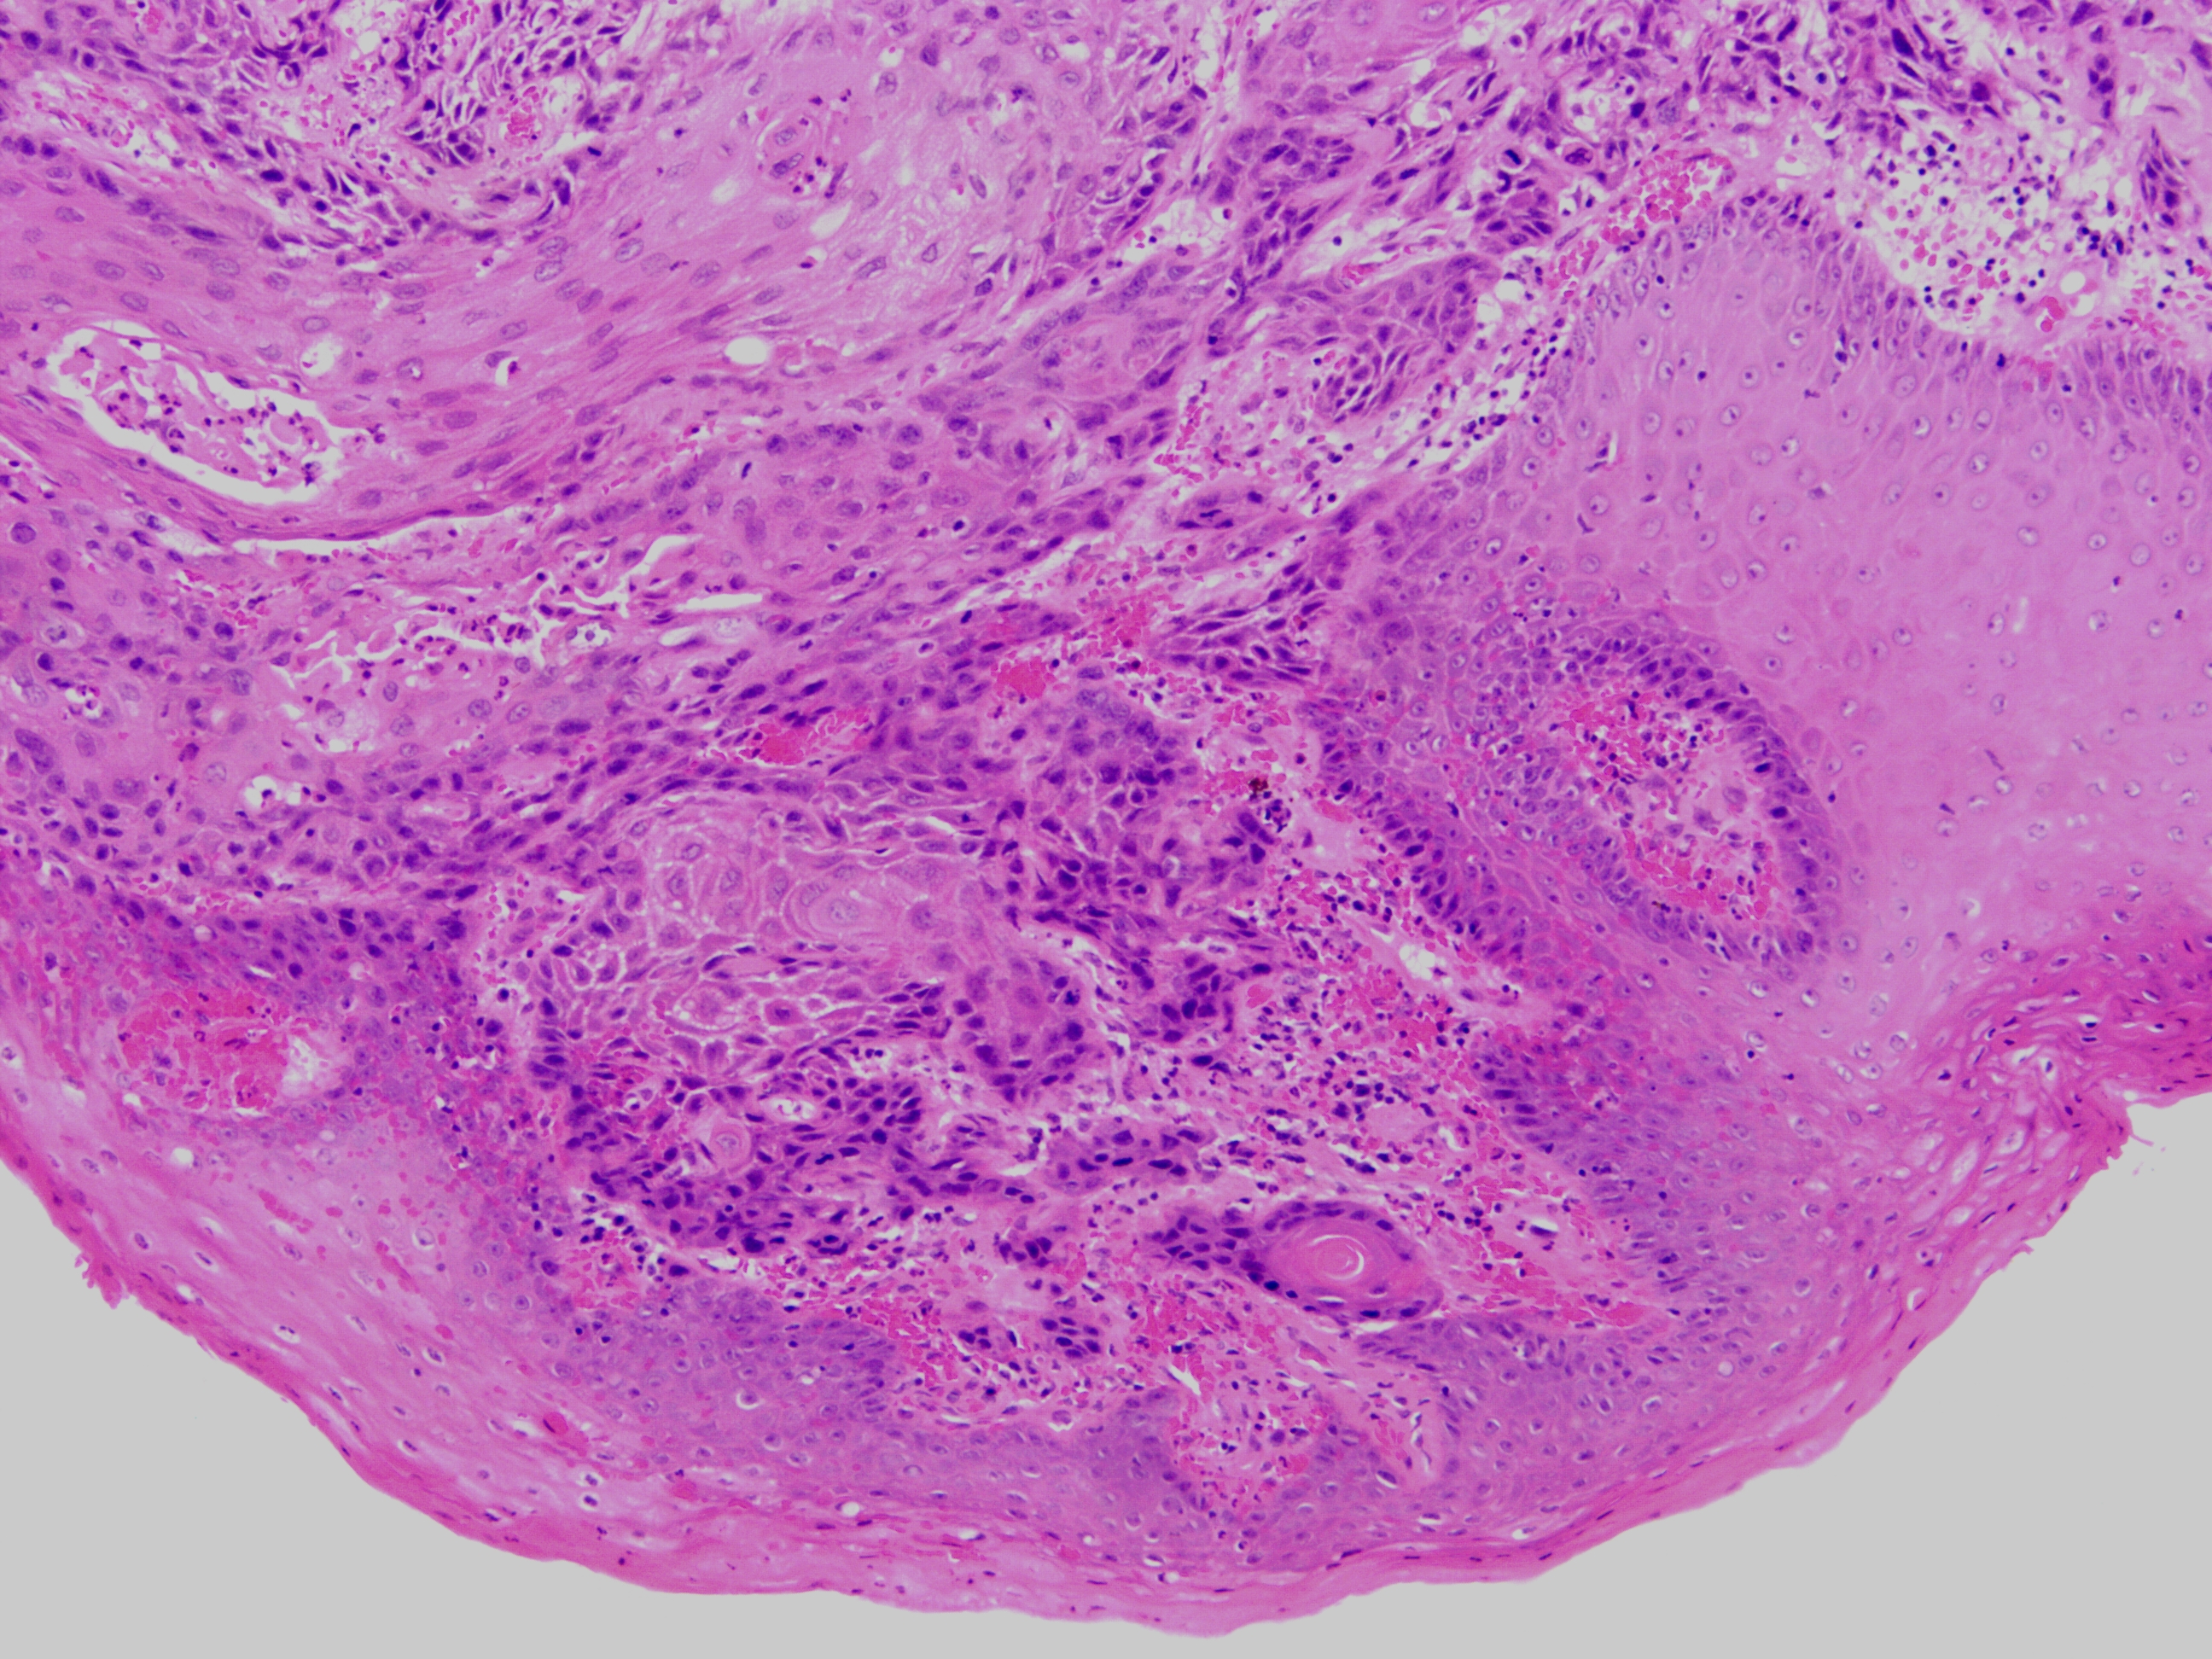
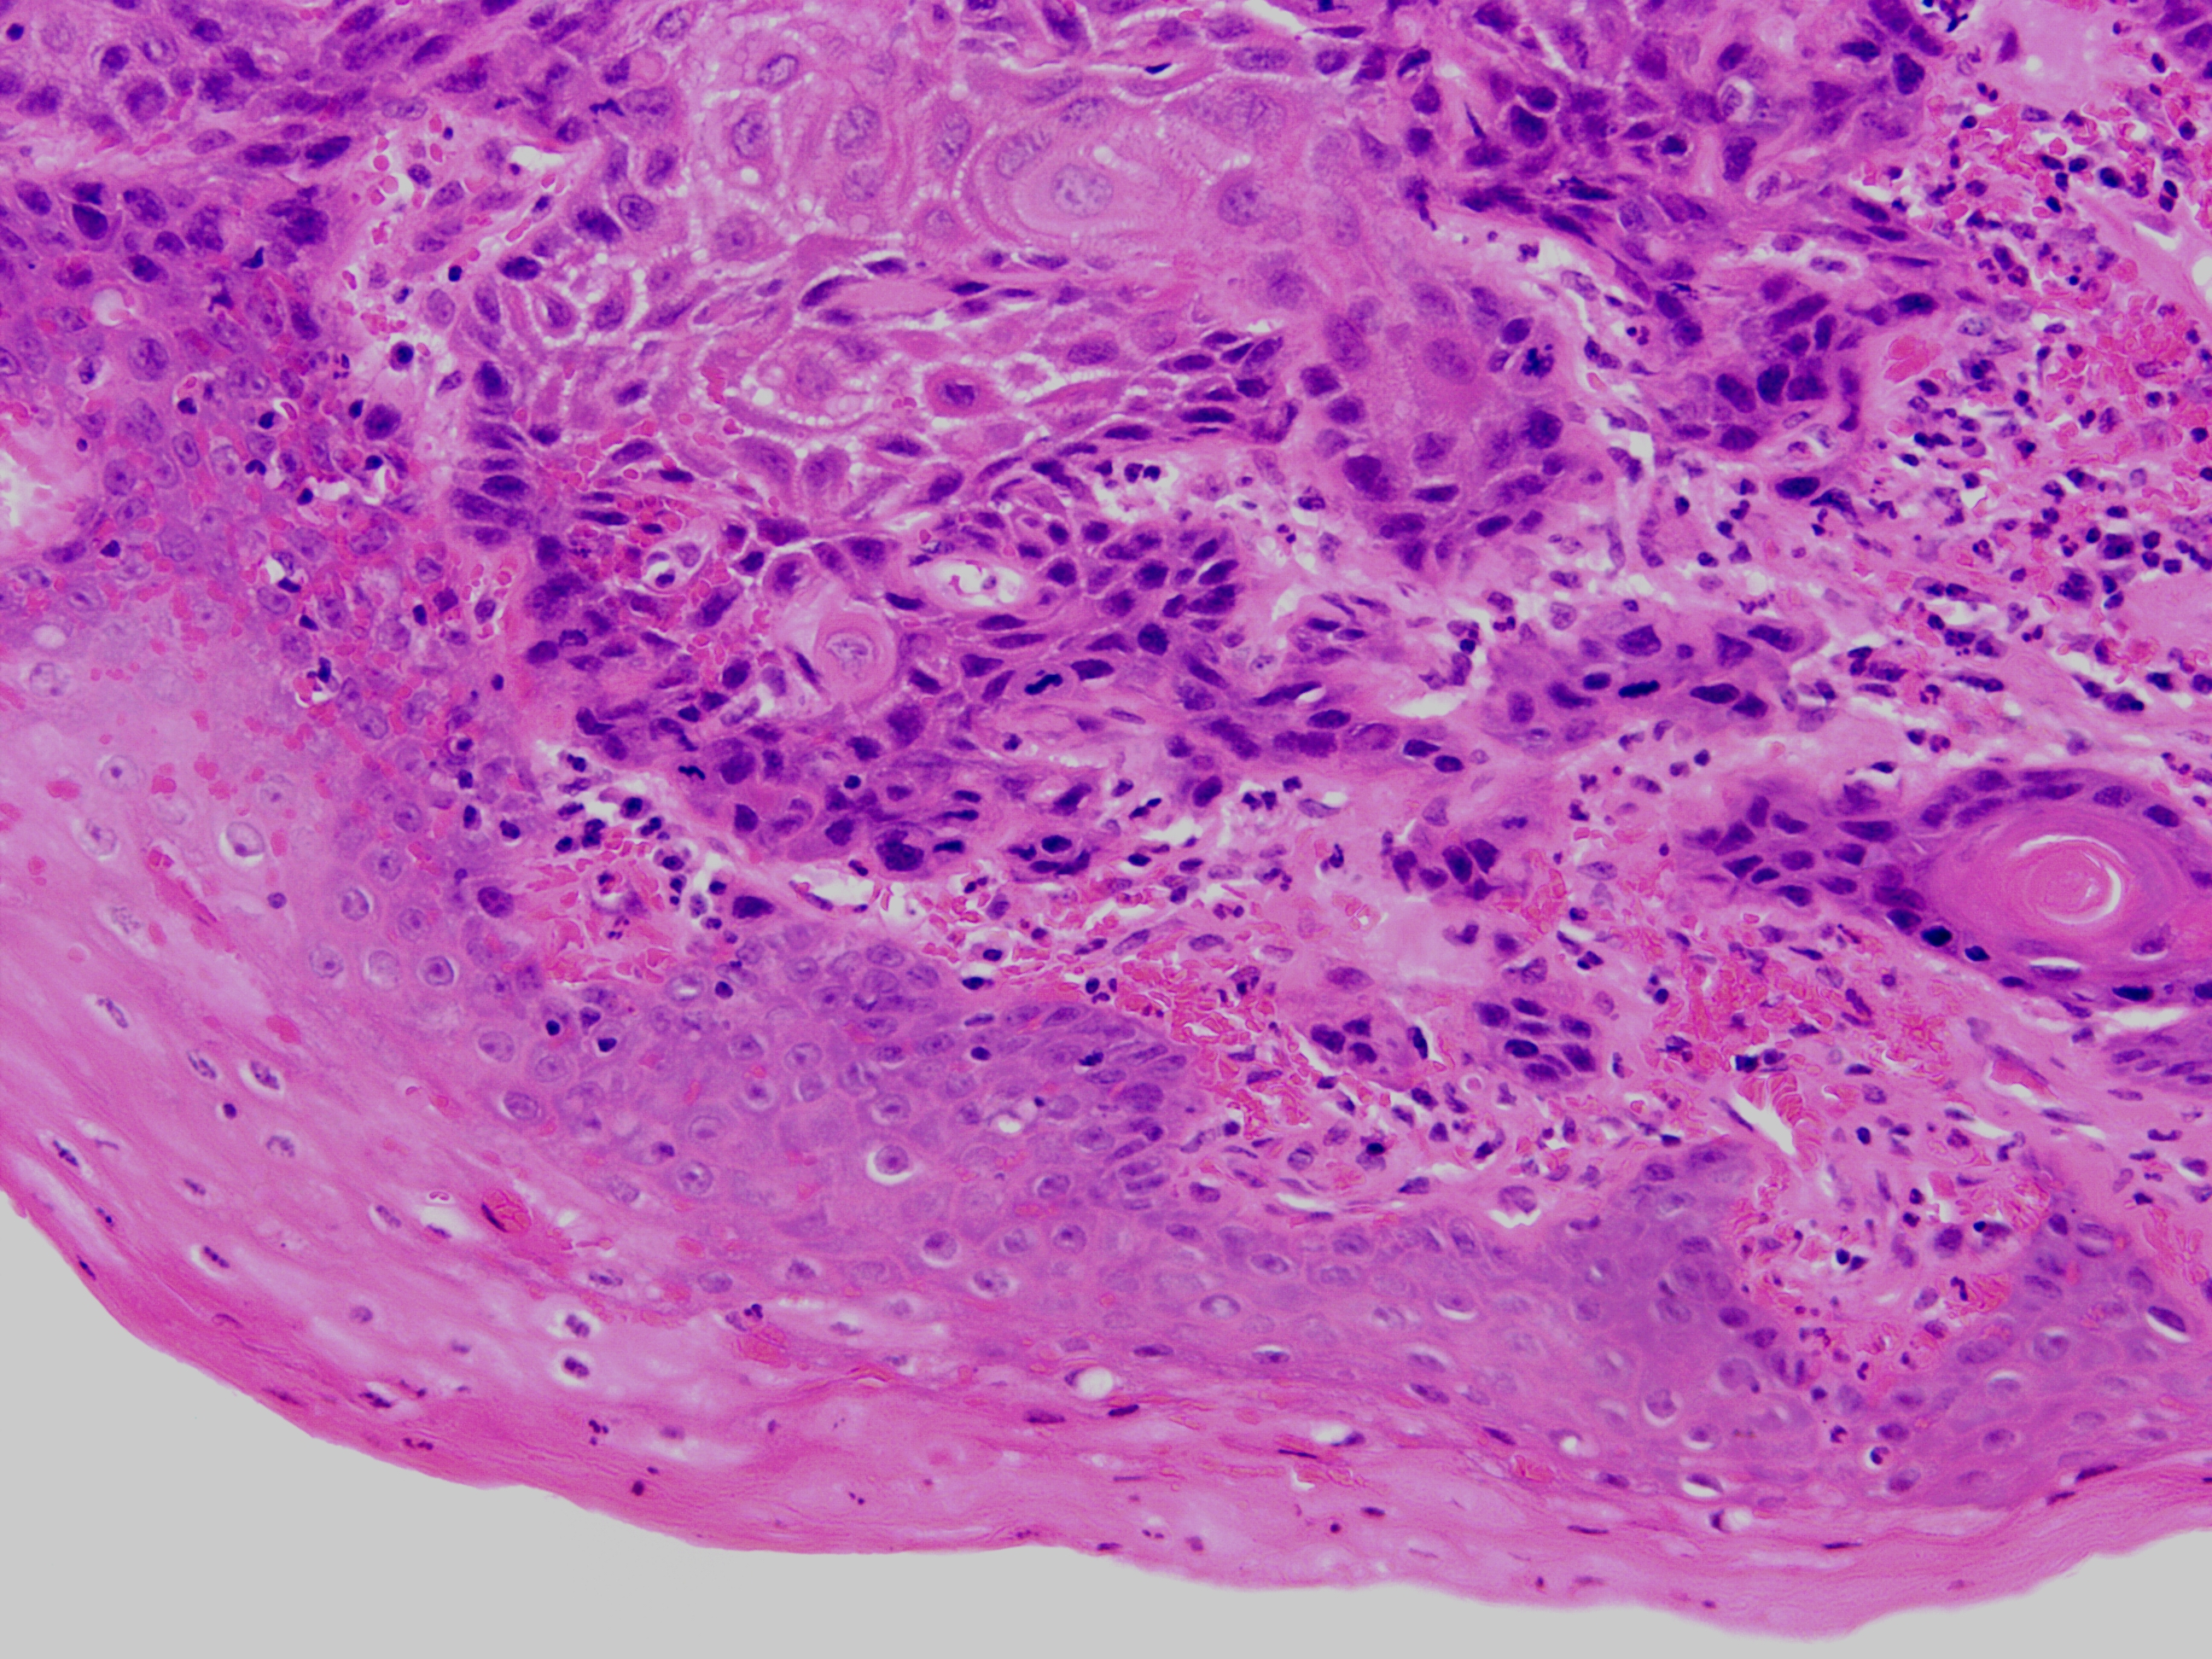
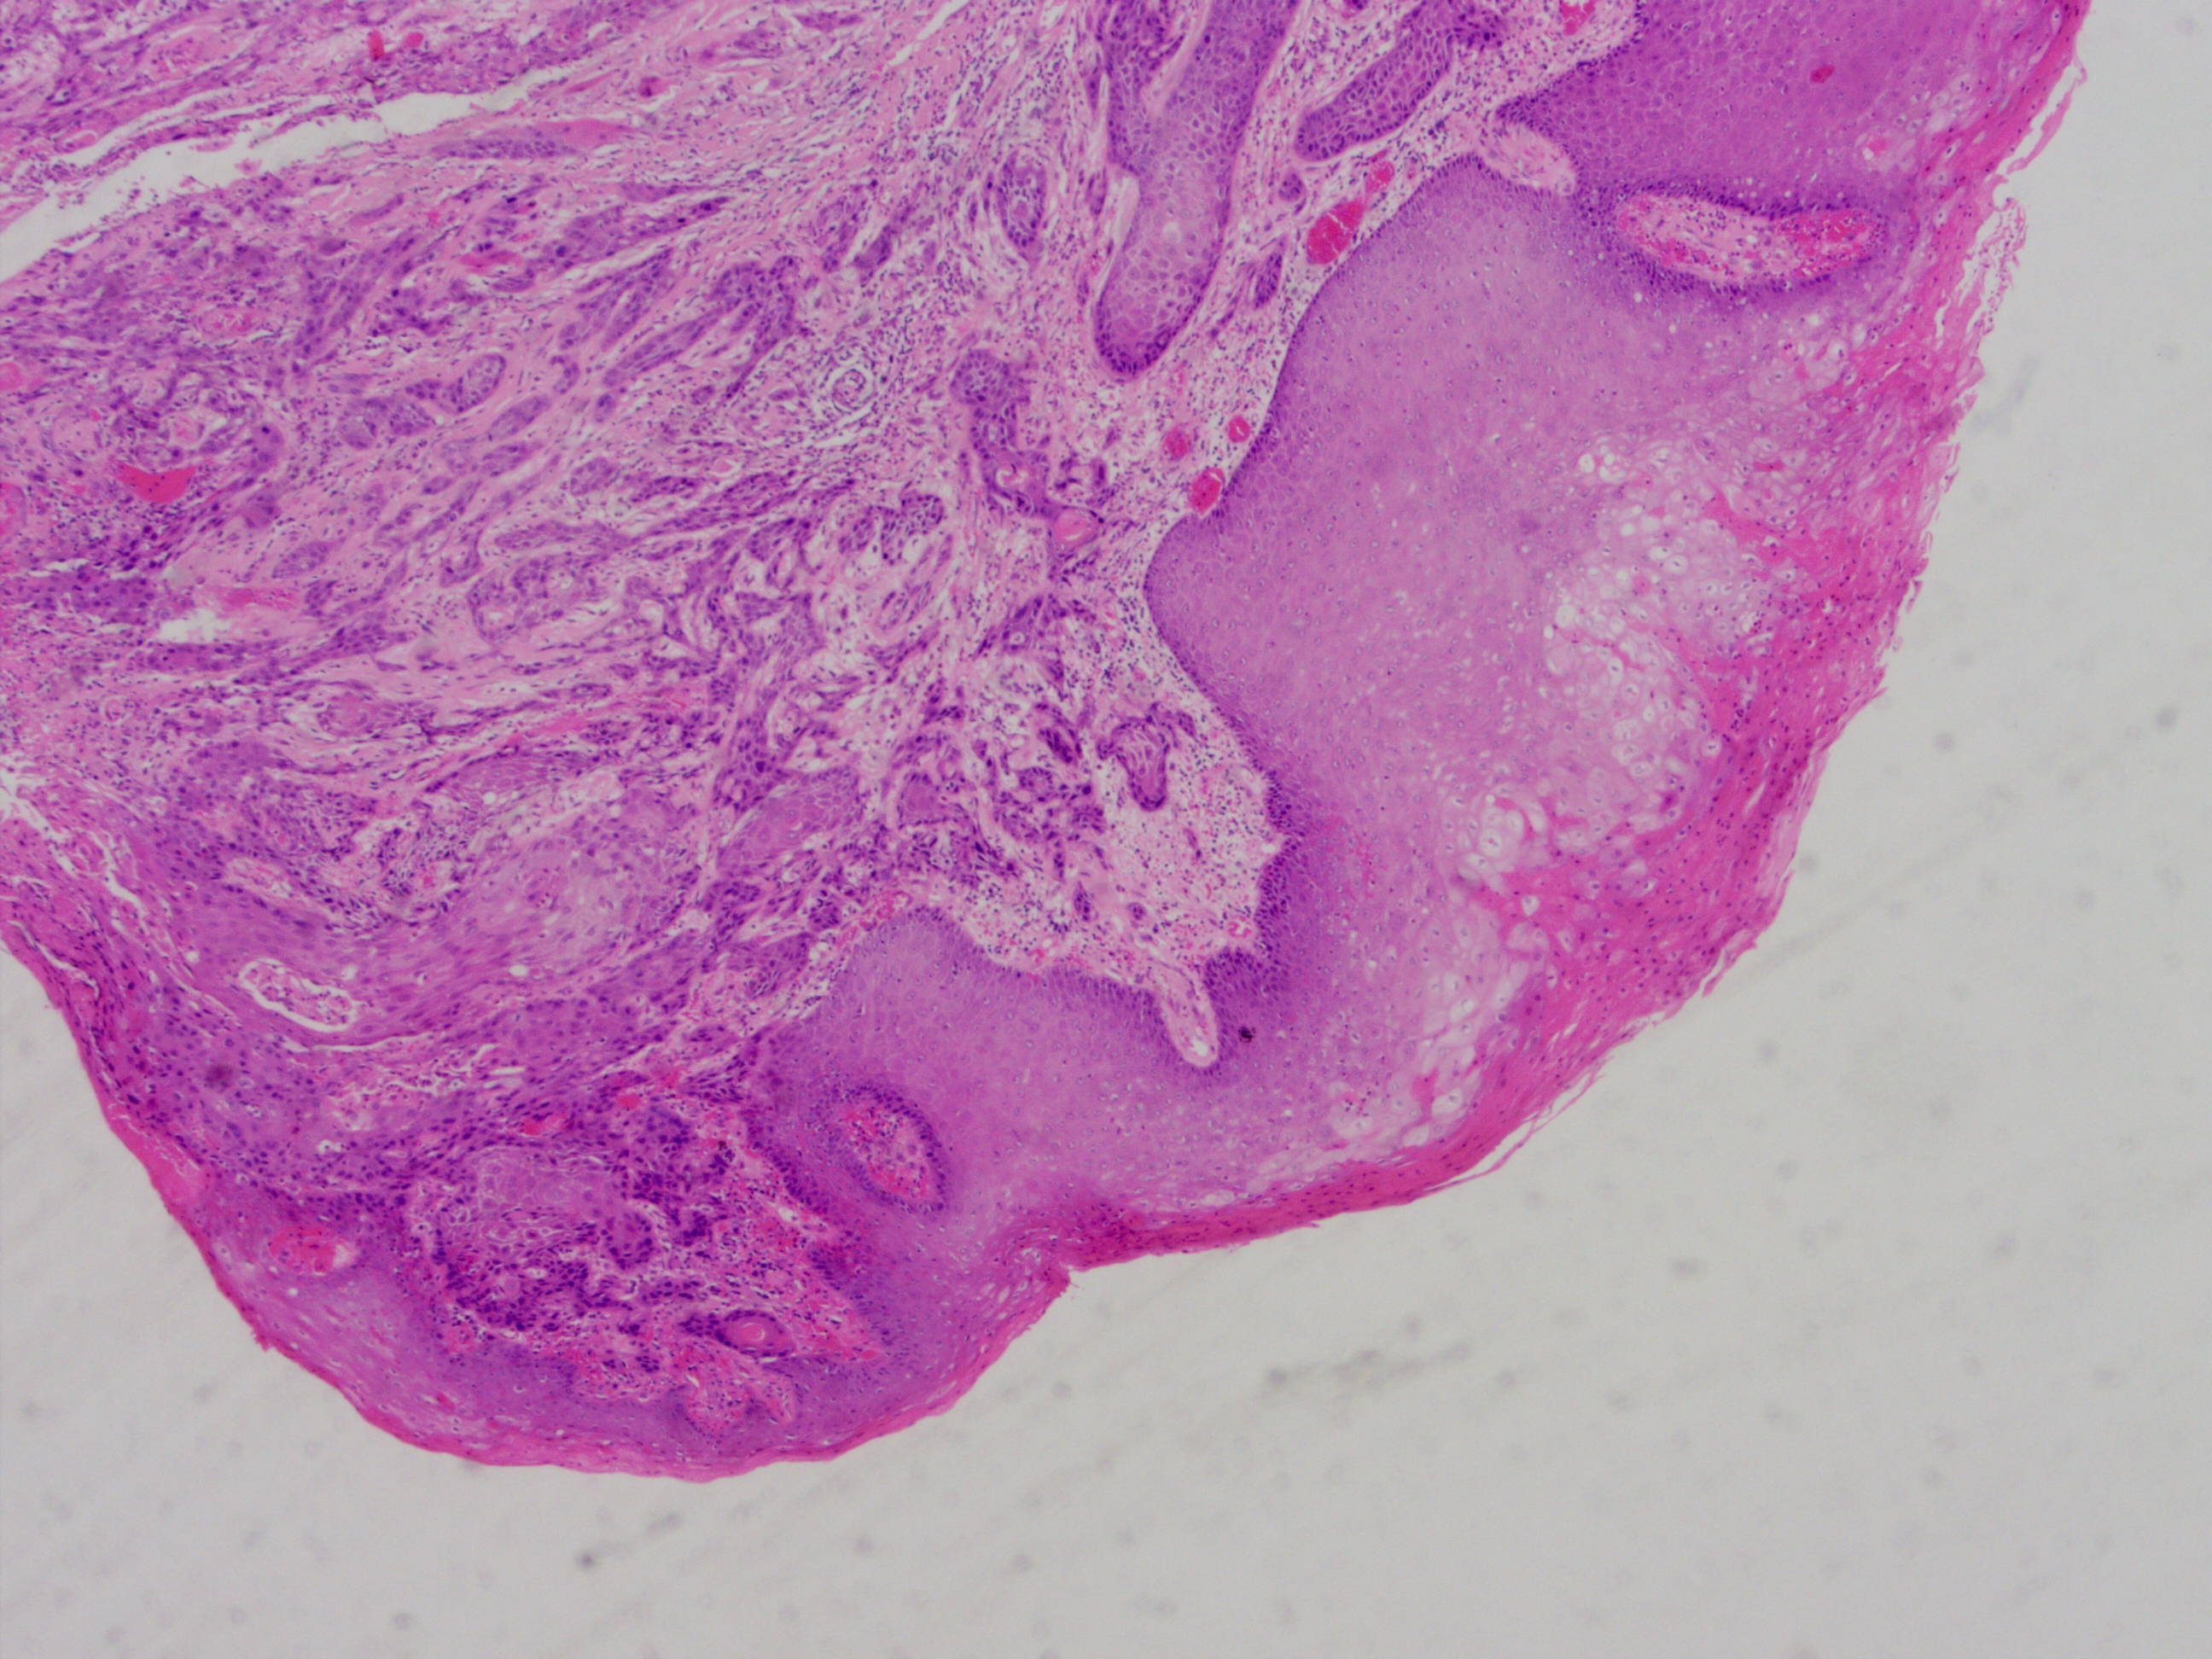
Histology of a lesion of the tongue (H&E). The pathologist photographed the tumor using 10x, 20x and 4x objectives, in that order.
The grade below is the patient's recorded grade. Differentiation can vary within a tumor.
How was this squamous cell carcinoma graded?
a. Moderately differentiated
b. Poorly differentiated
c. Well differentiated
Moderately differentiated (option a).